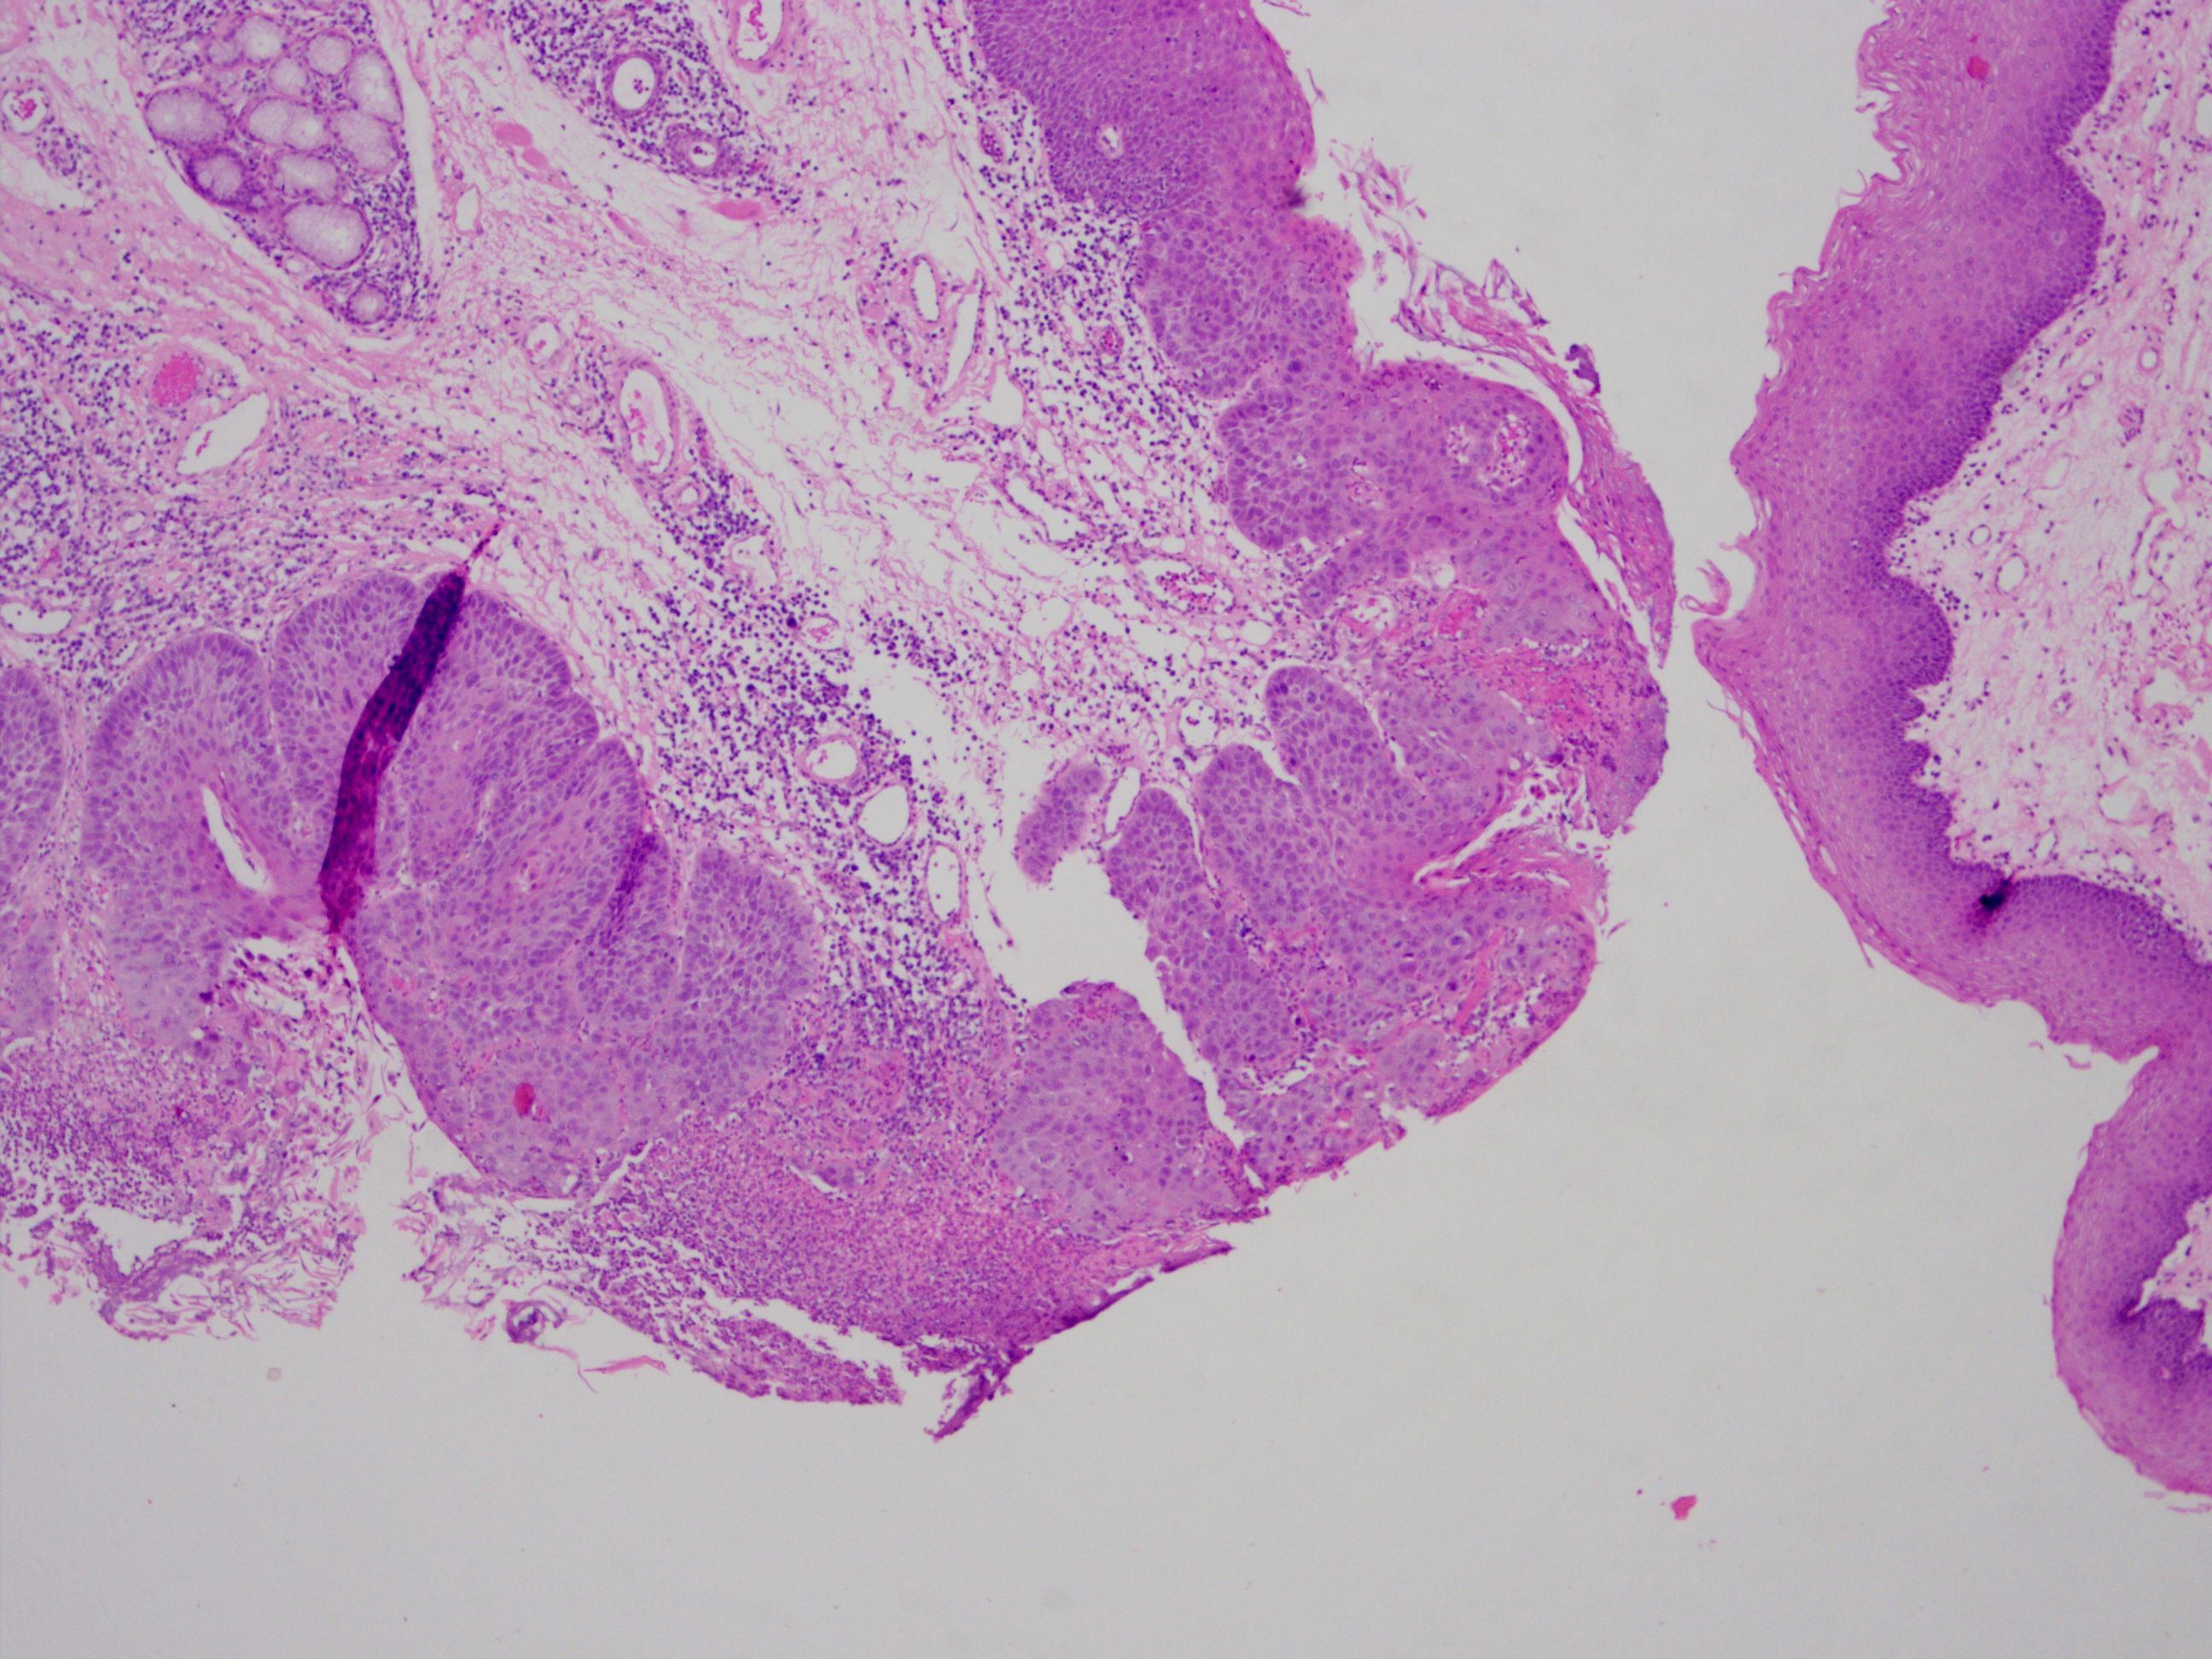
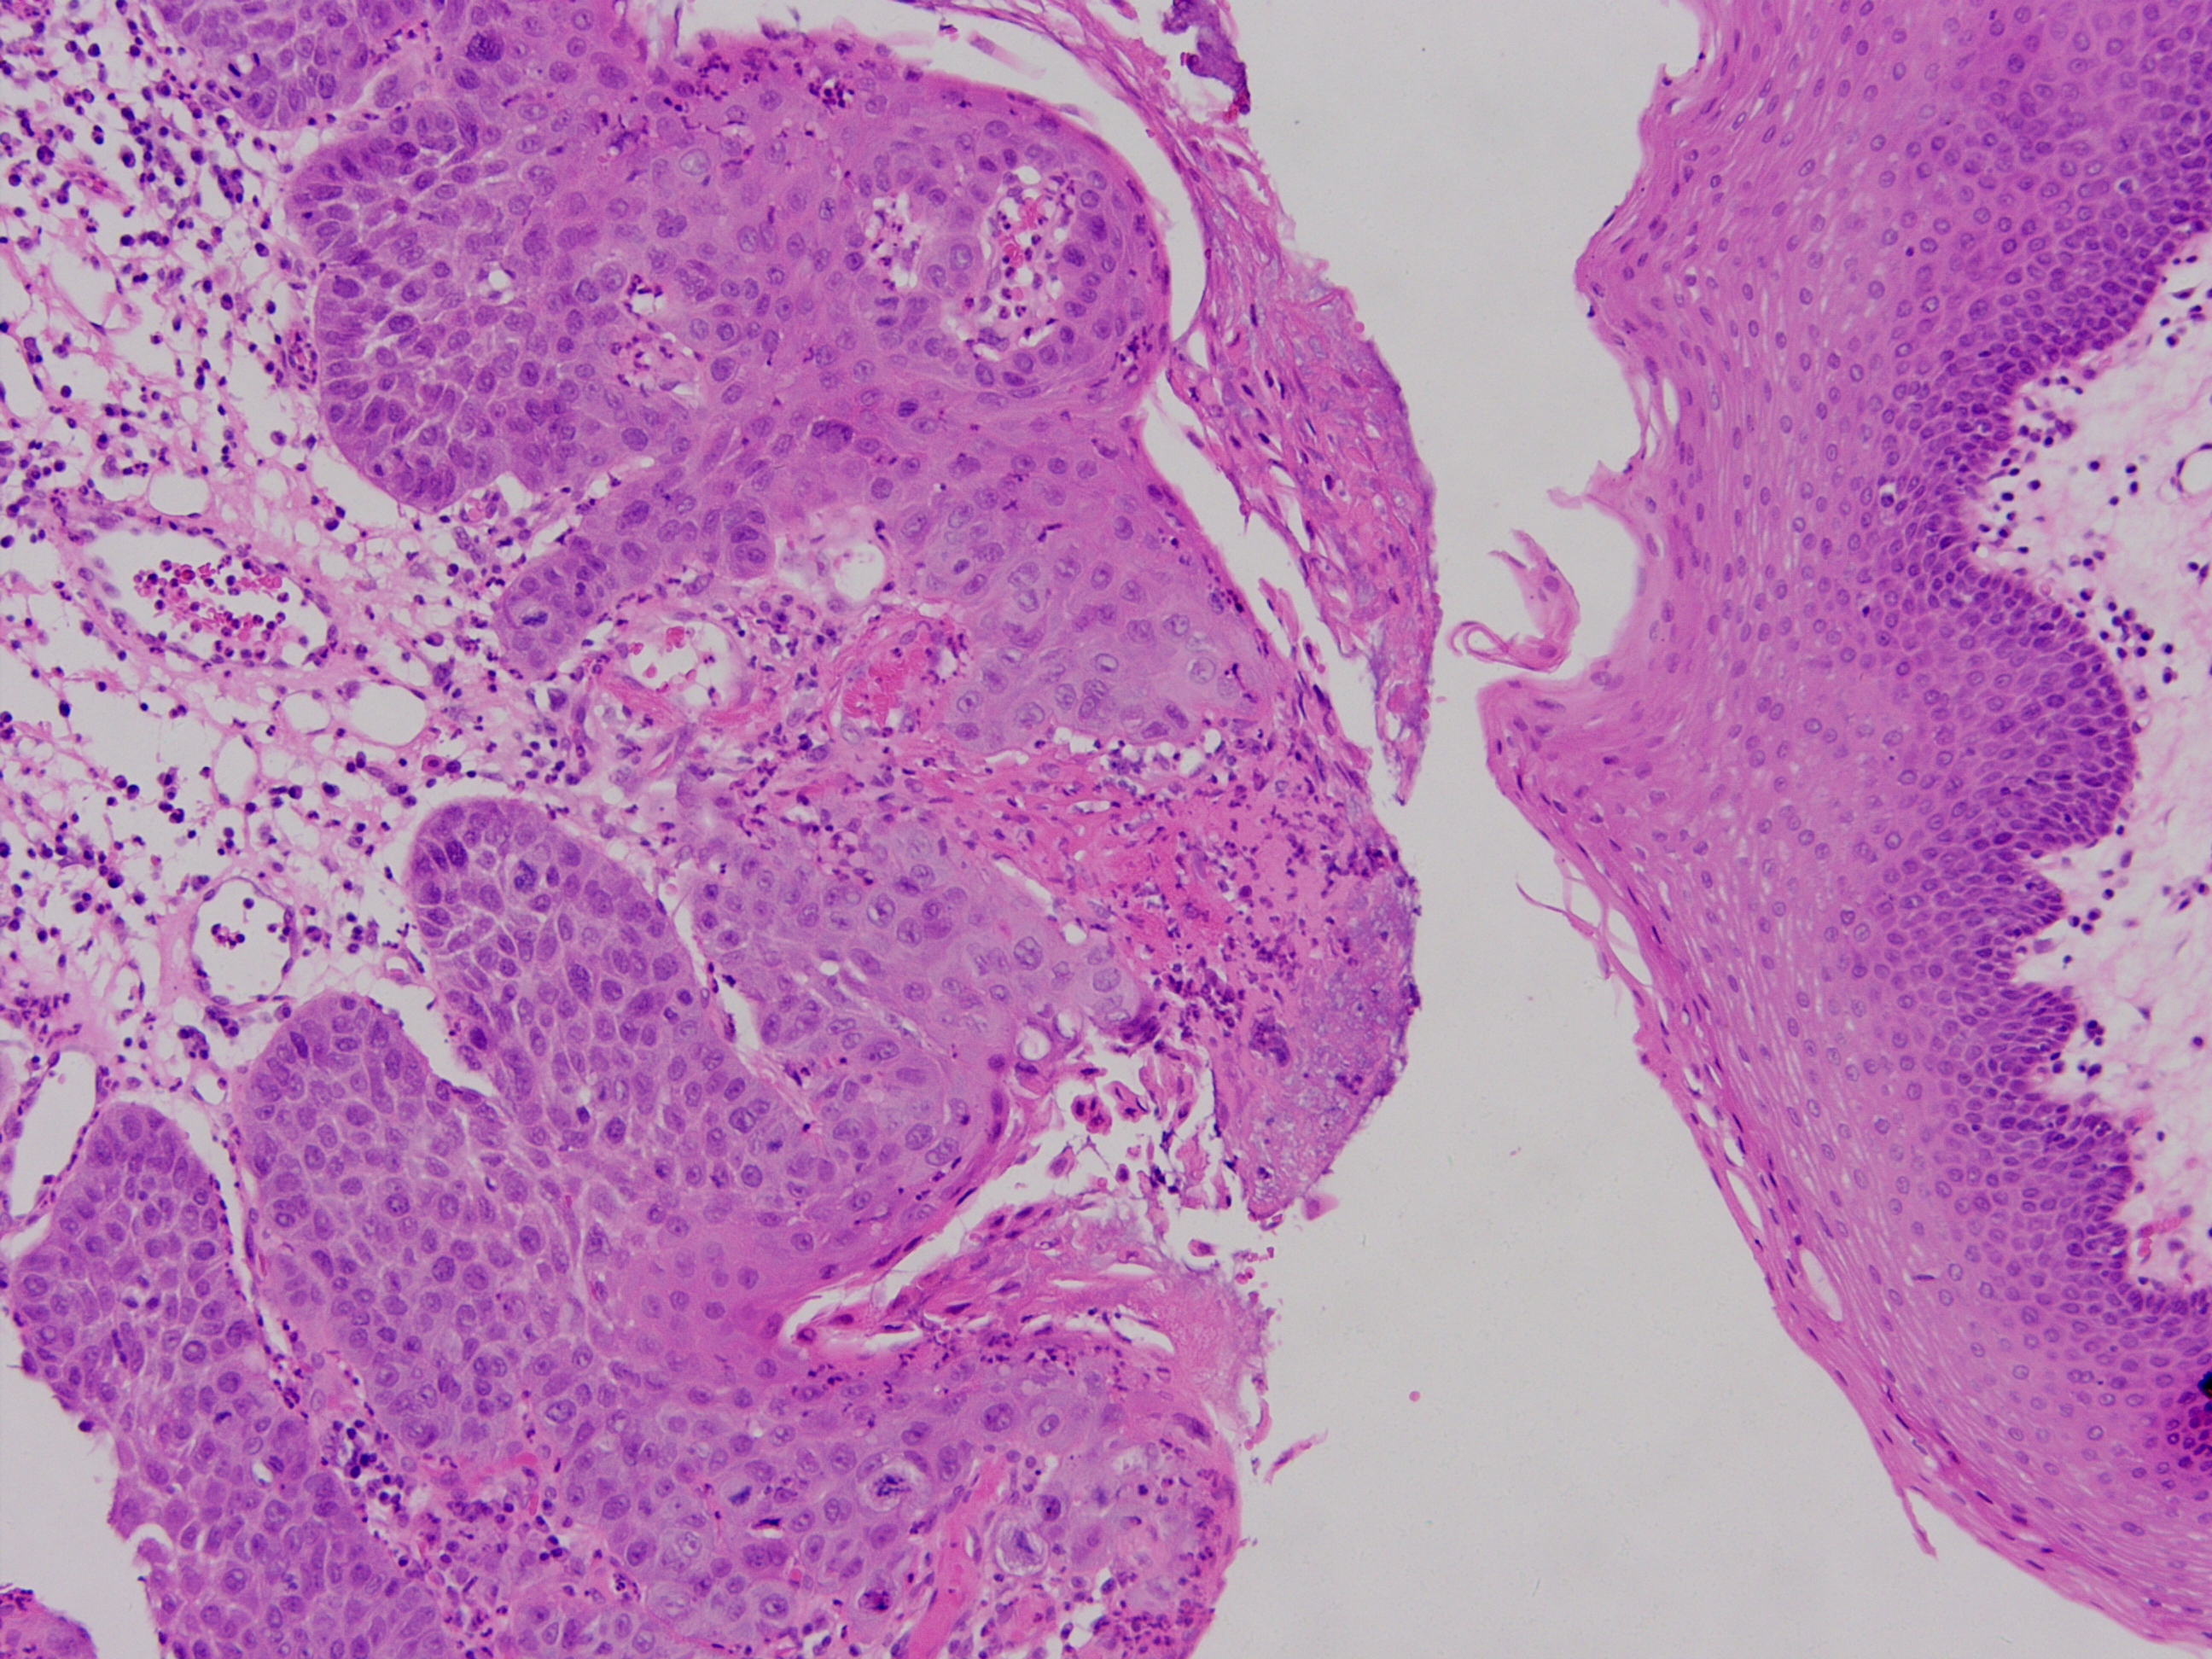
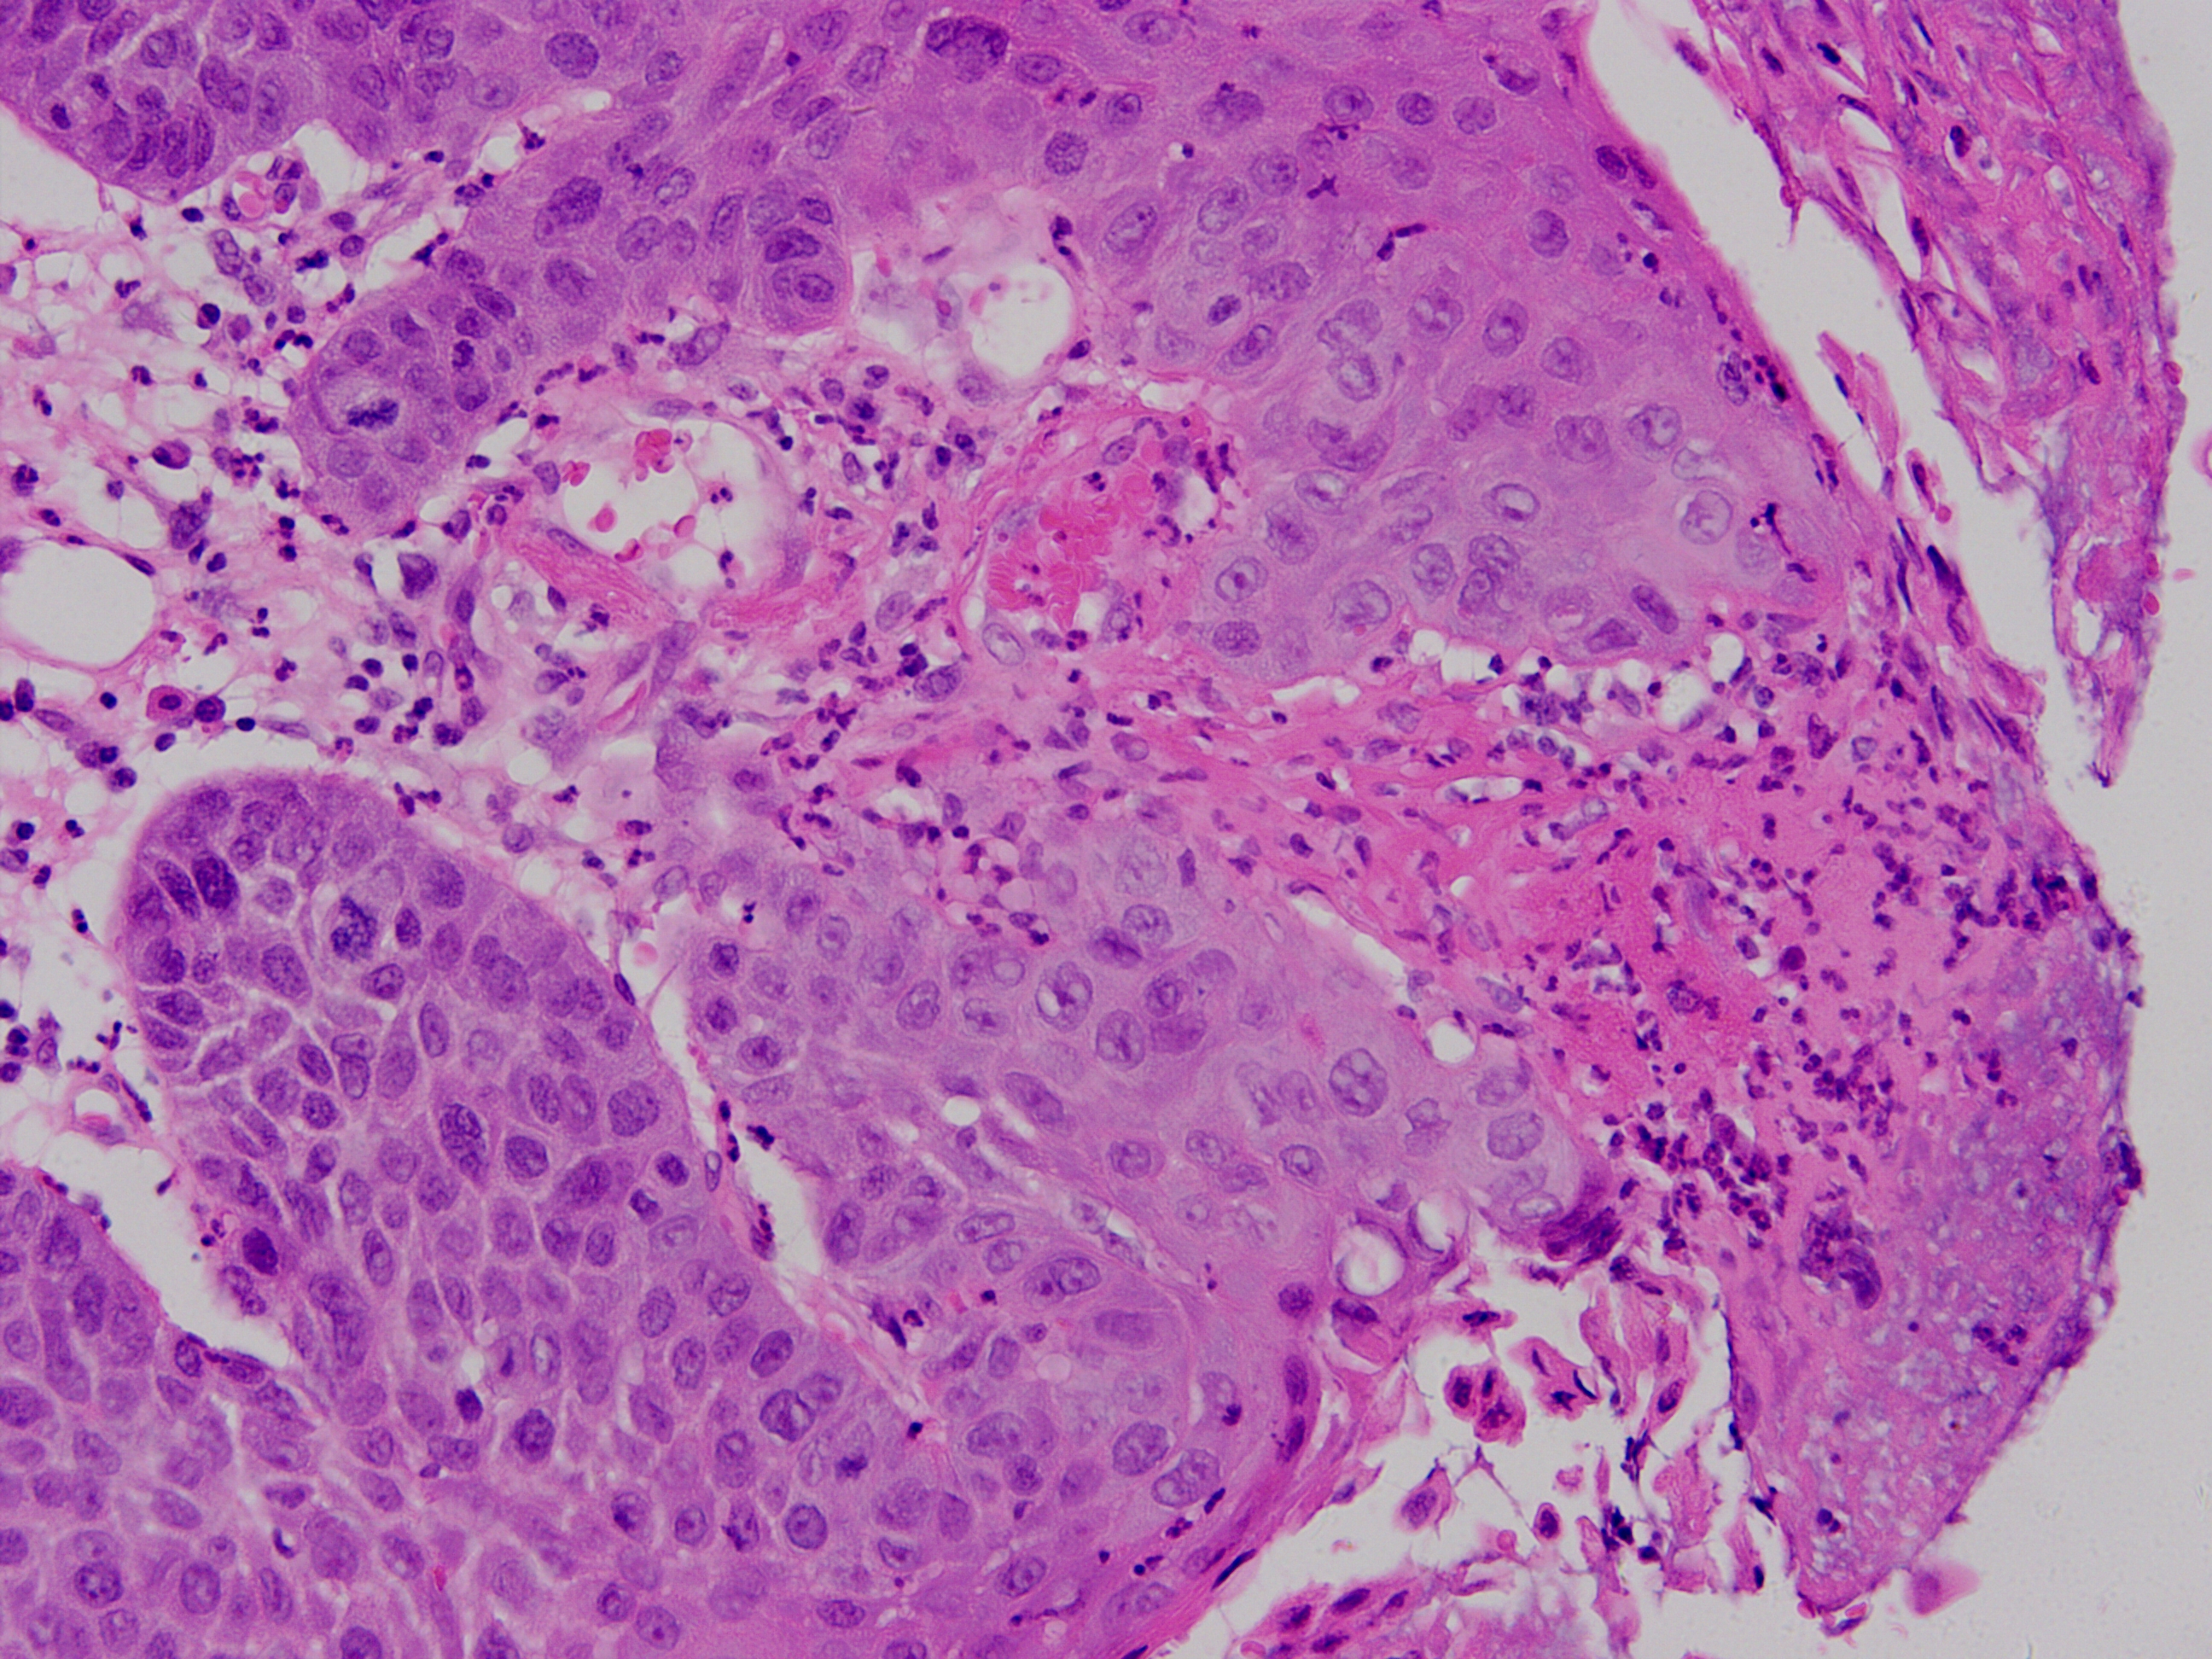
H&E section from the tongue showing the tumor with objectives of 4×, 10× and 20×, in that order.
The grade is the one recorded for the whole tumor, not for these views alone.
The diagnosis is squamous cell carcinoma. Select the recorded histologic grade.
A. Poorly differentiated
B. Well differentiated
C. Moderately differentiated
Moderately differentiated (option C).